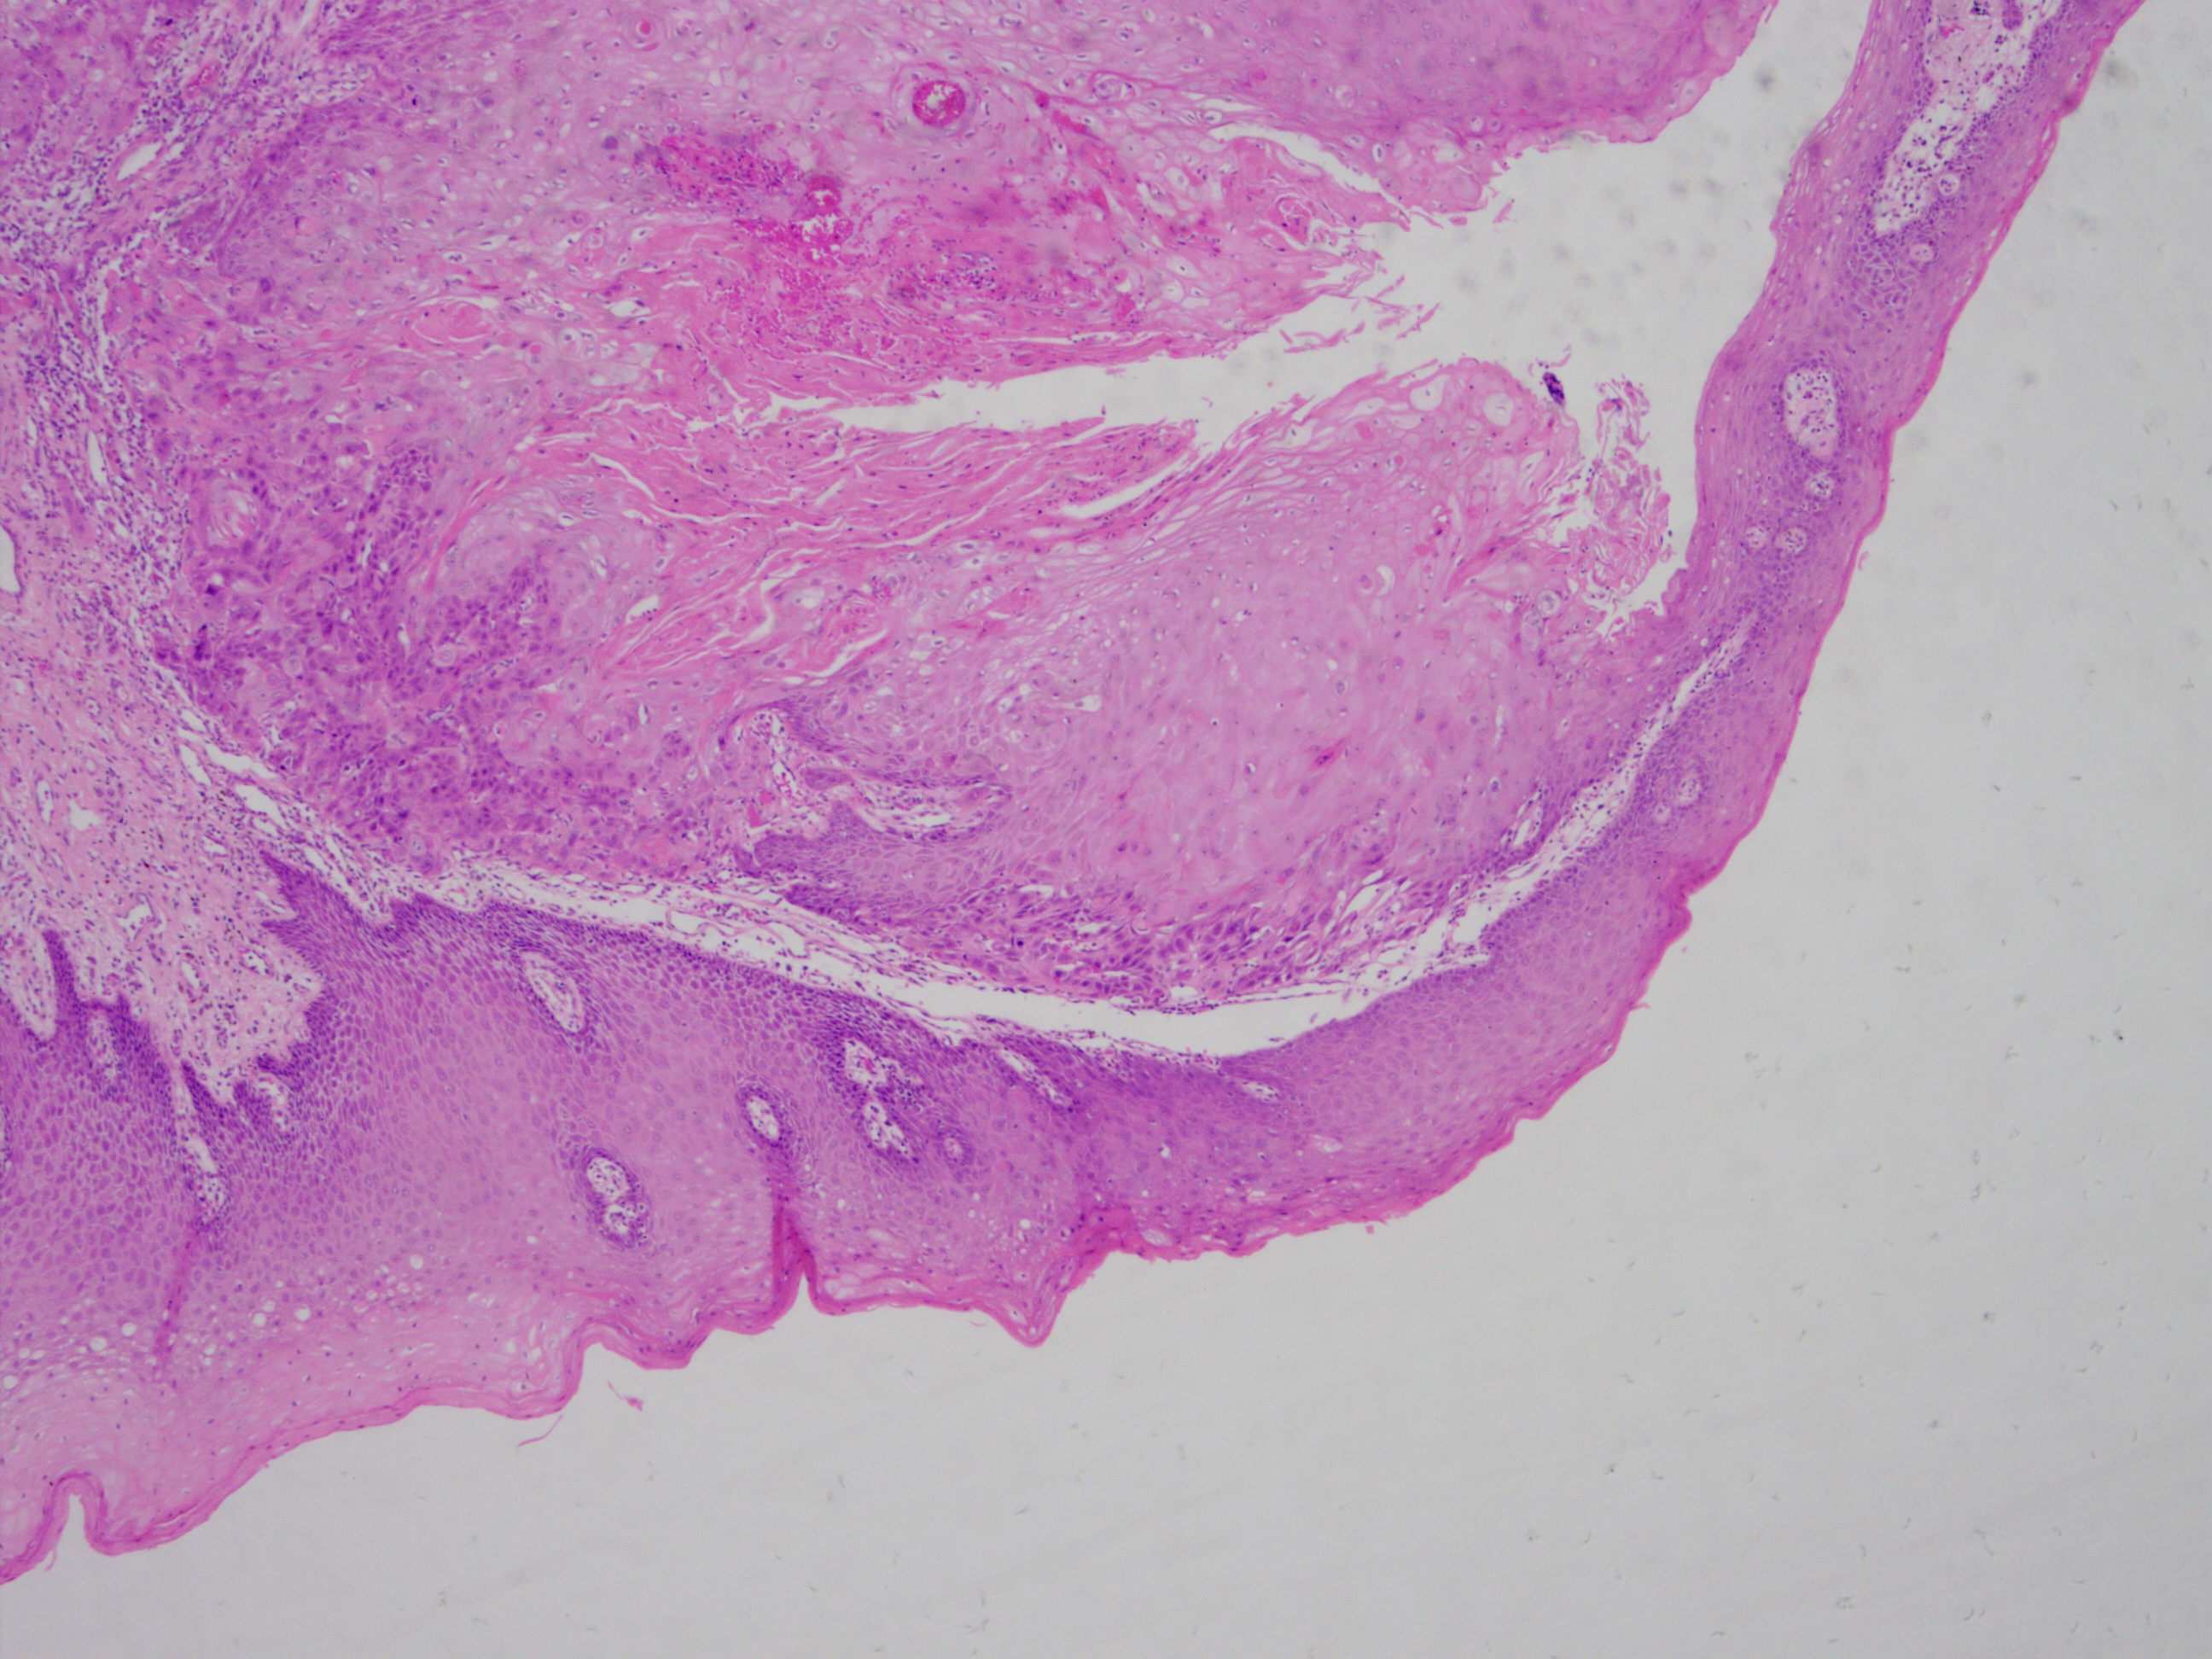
Figure 1. H&E, original magnification x40.
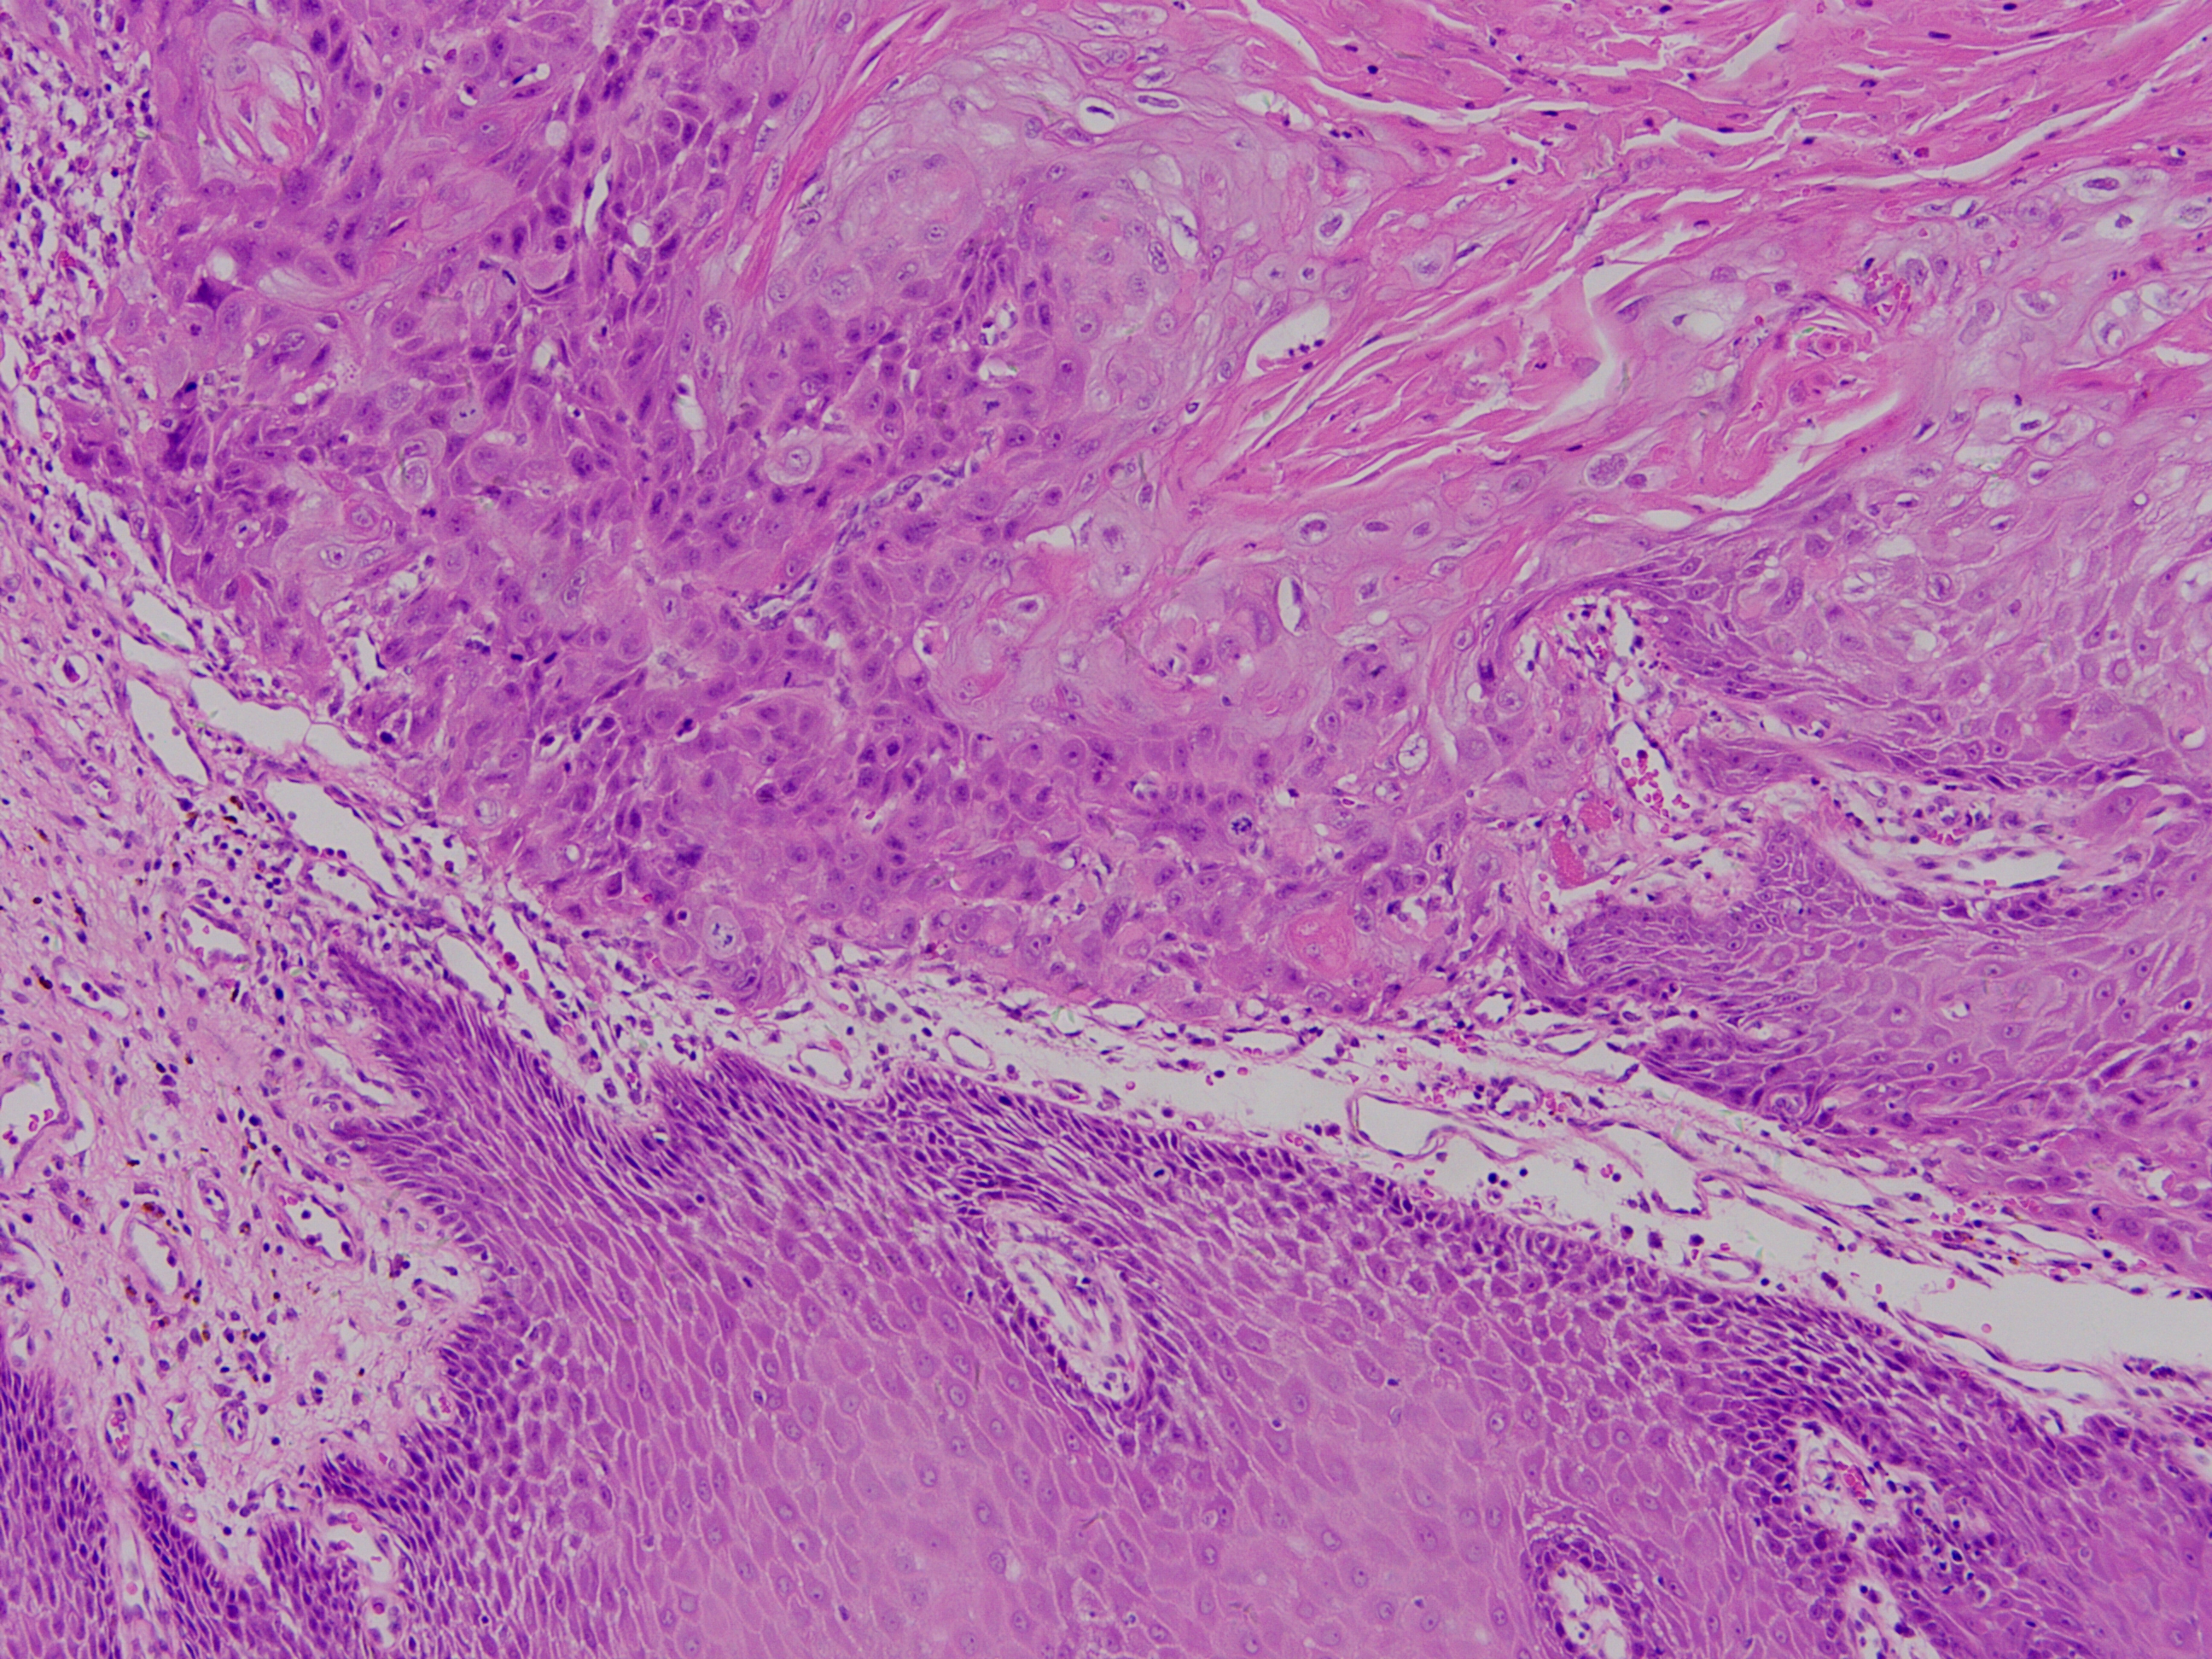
Figure 2. H&E, original magnification x100.
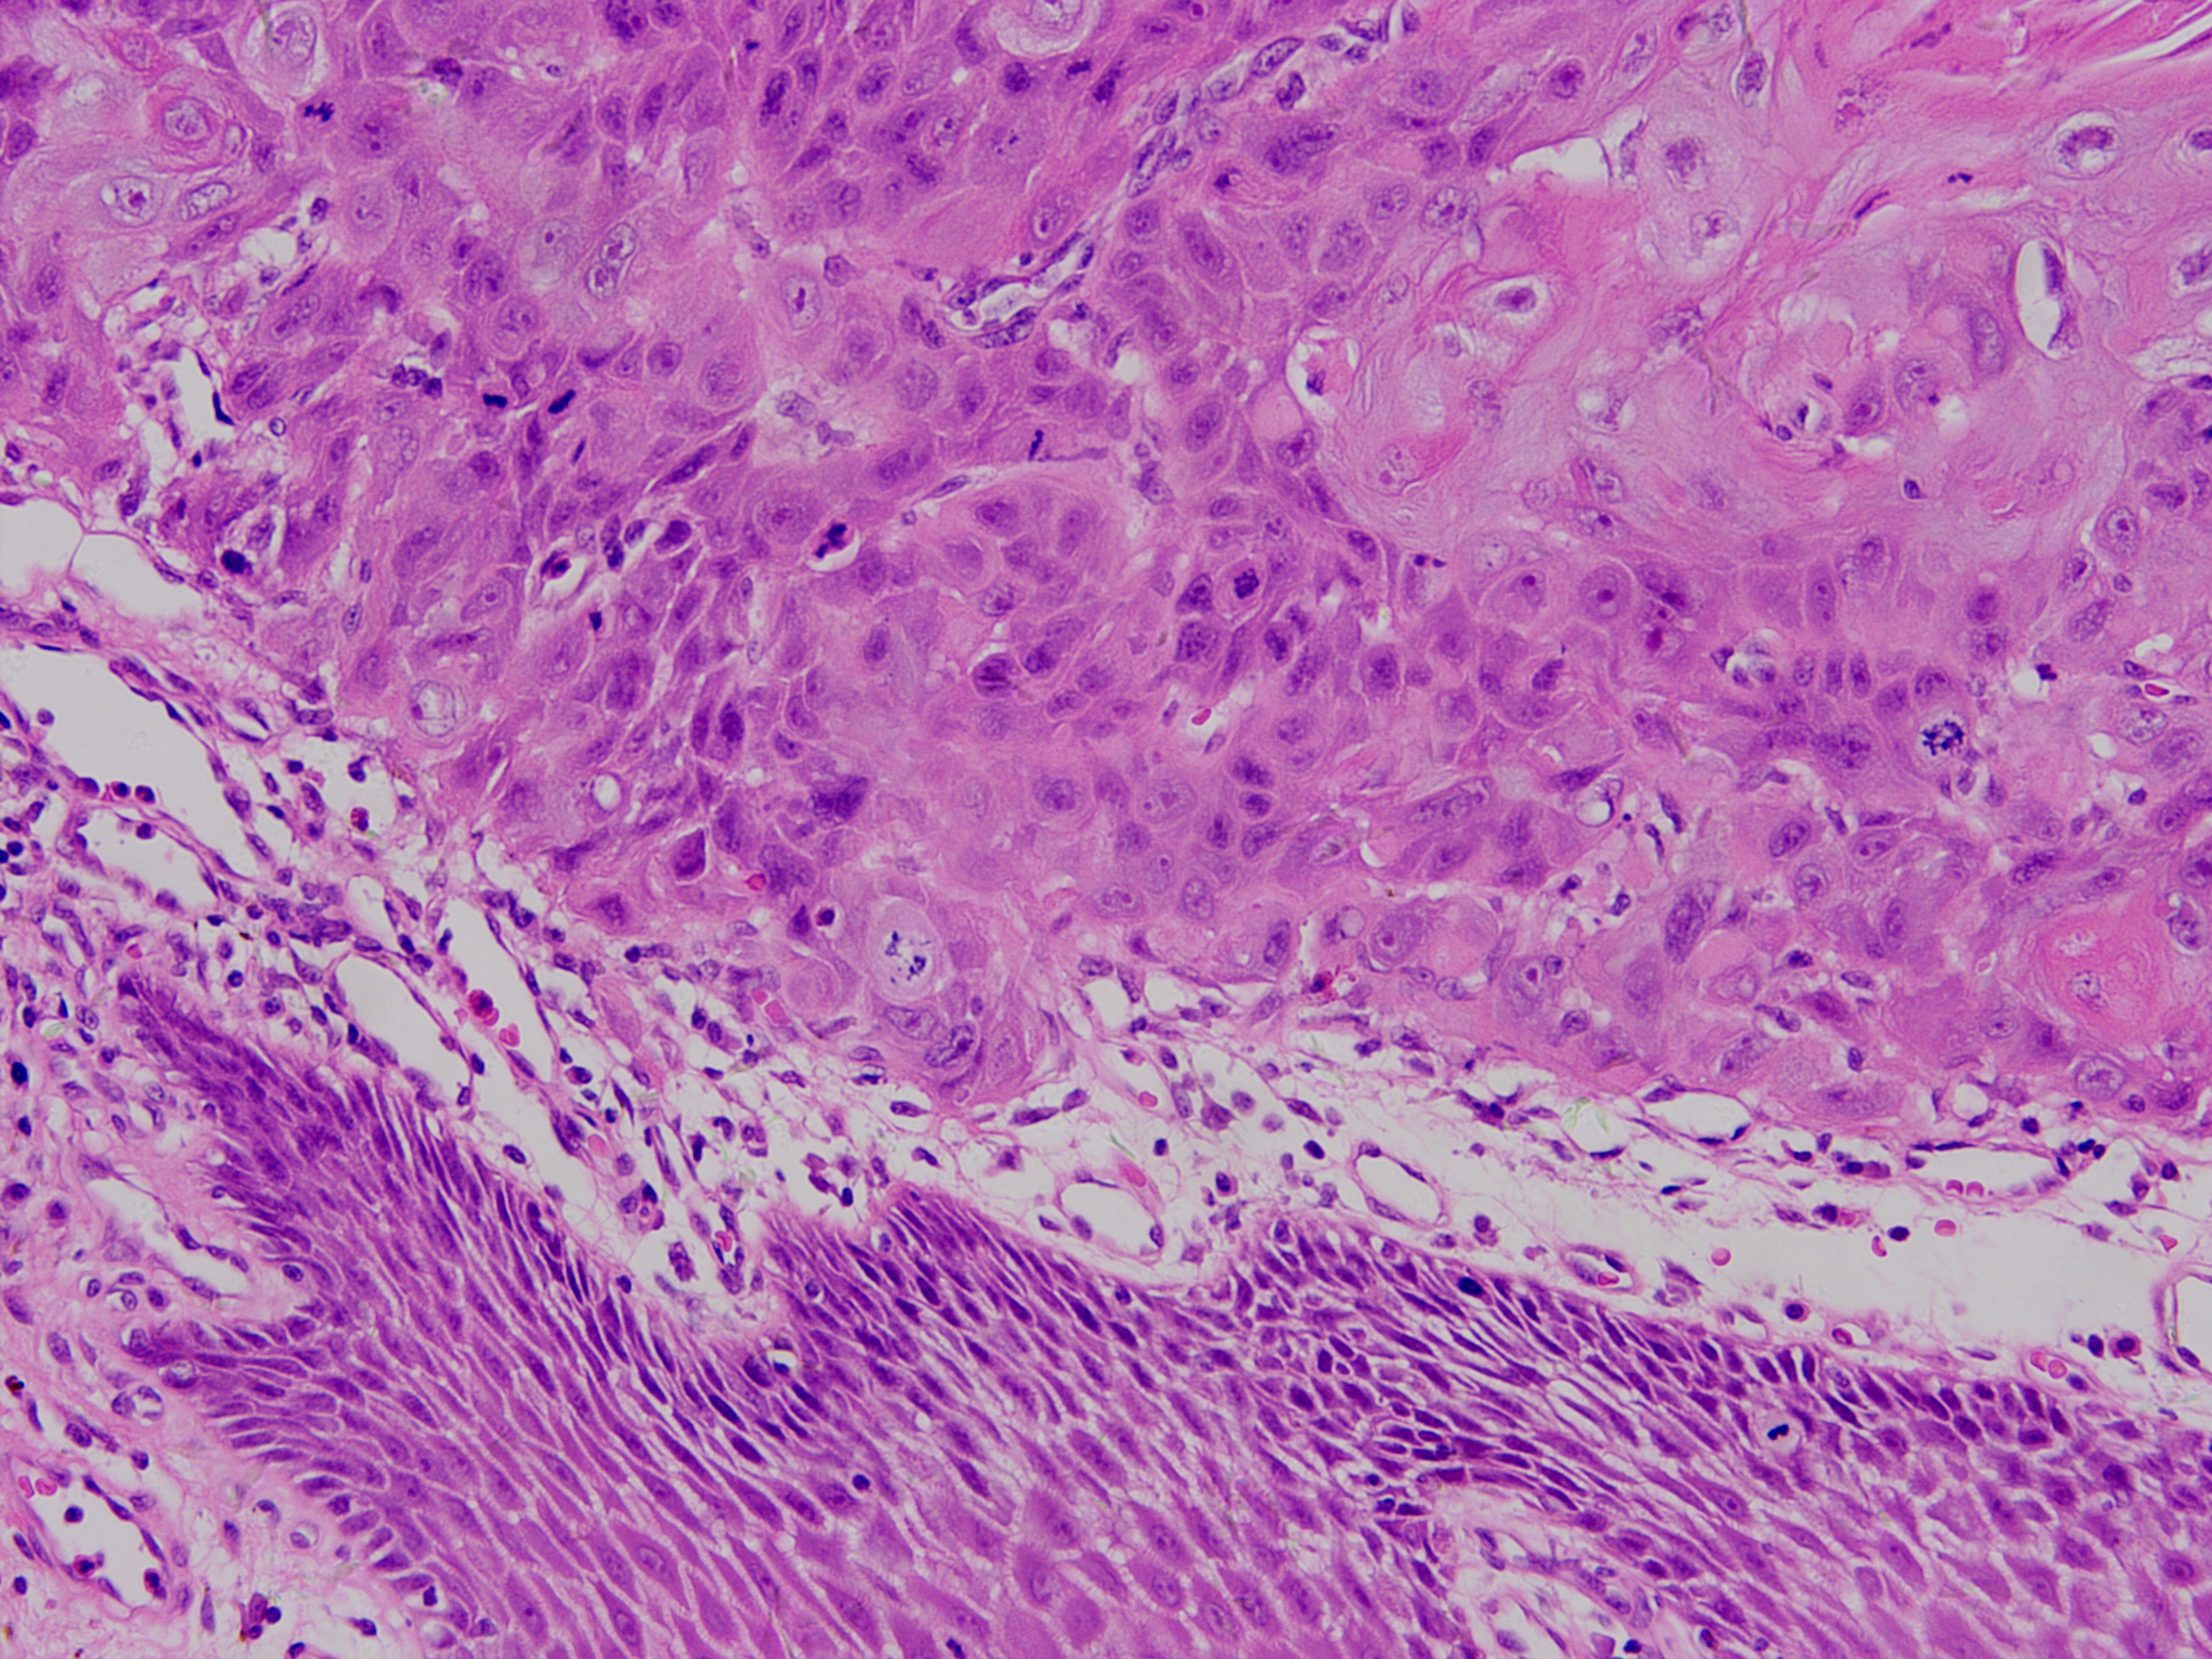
Figure 3. H&E, original magnification x200.
H&E section from the tongue showing the tumor.
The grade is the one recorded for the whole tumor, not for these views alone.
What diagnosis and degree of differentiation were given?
Oral squamous cell carcinoma, well differentiated.